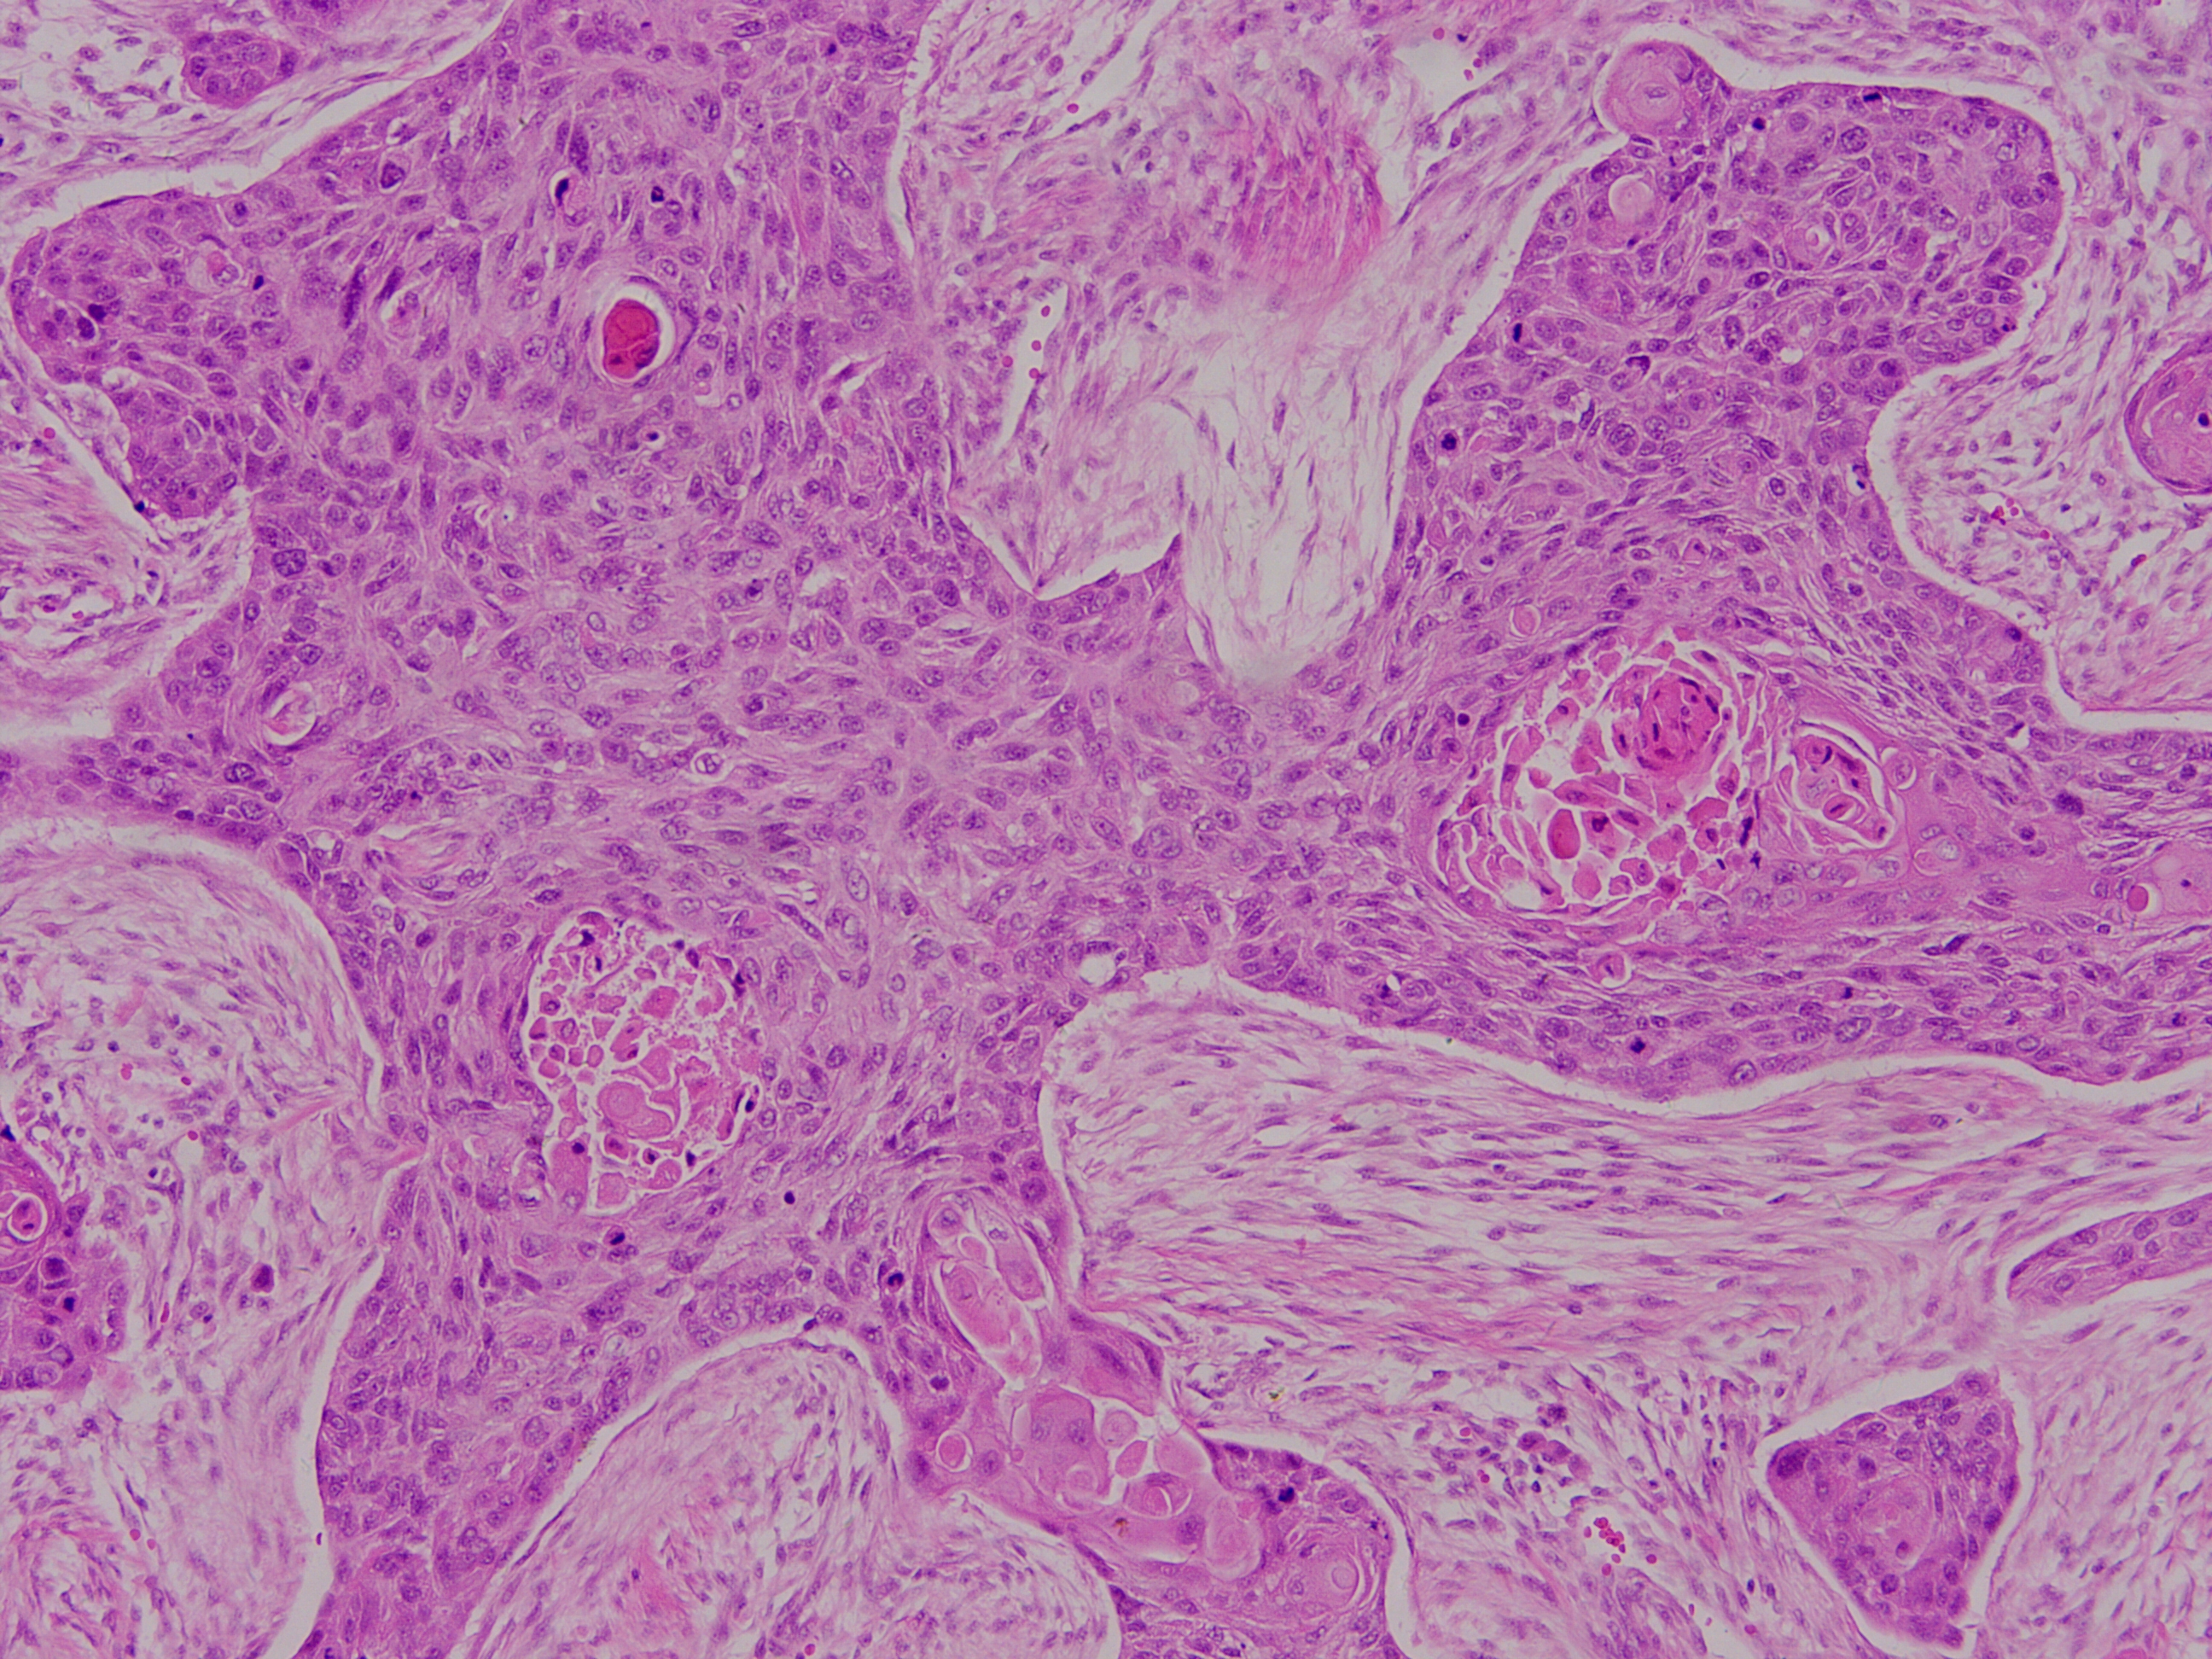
View 1: ×100.
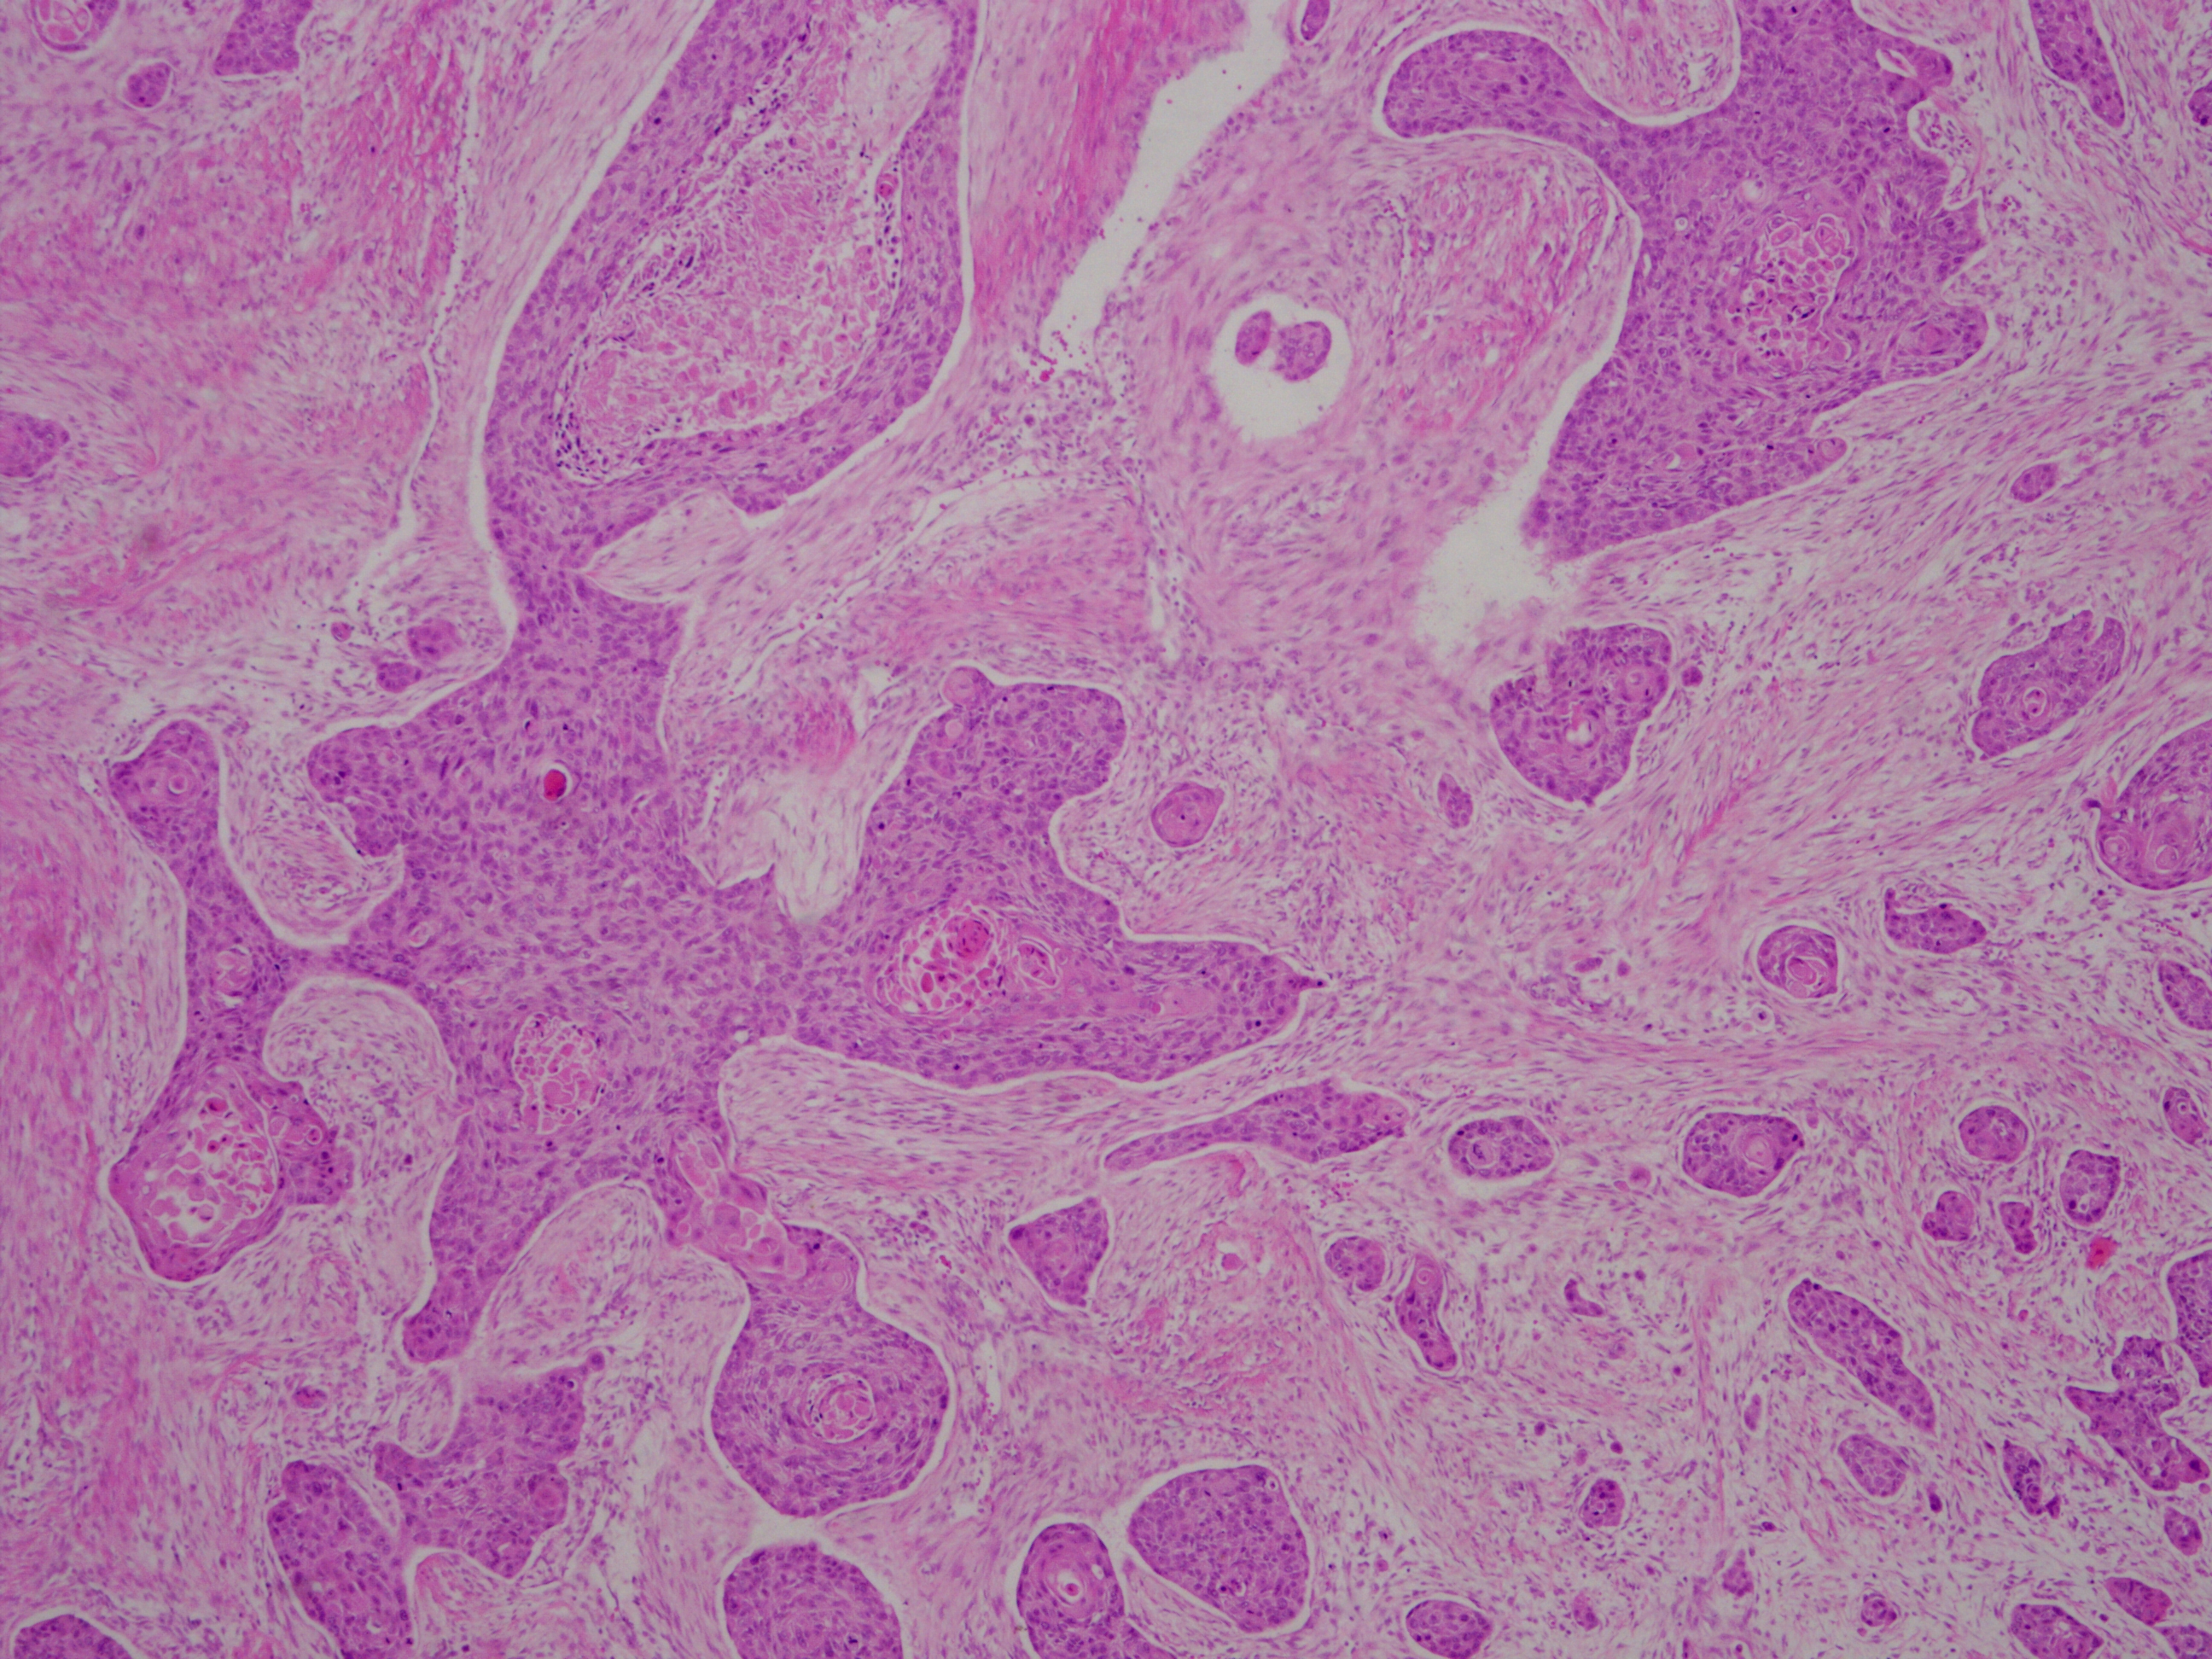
View 2: ×40.
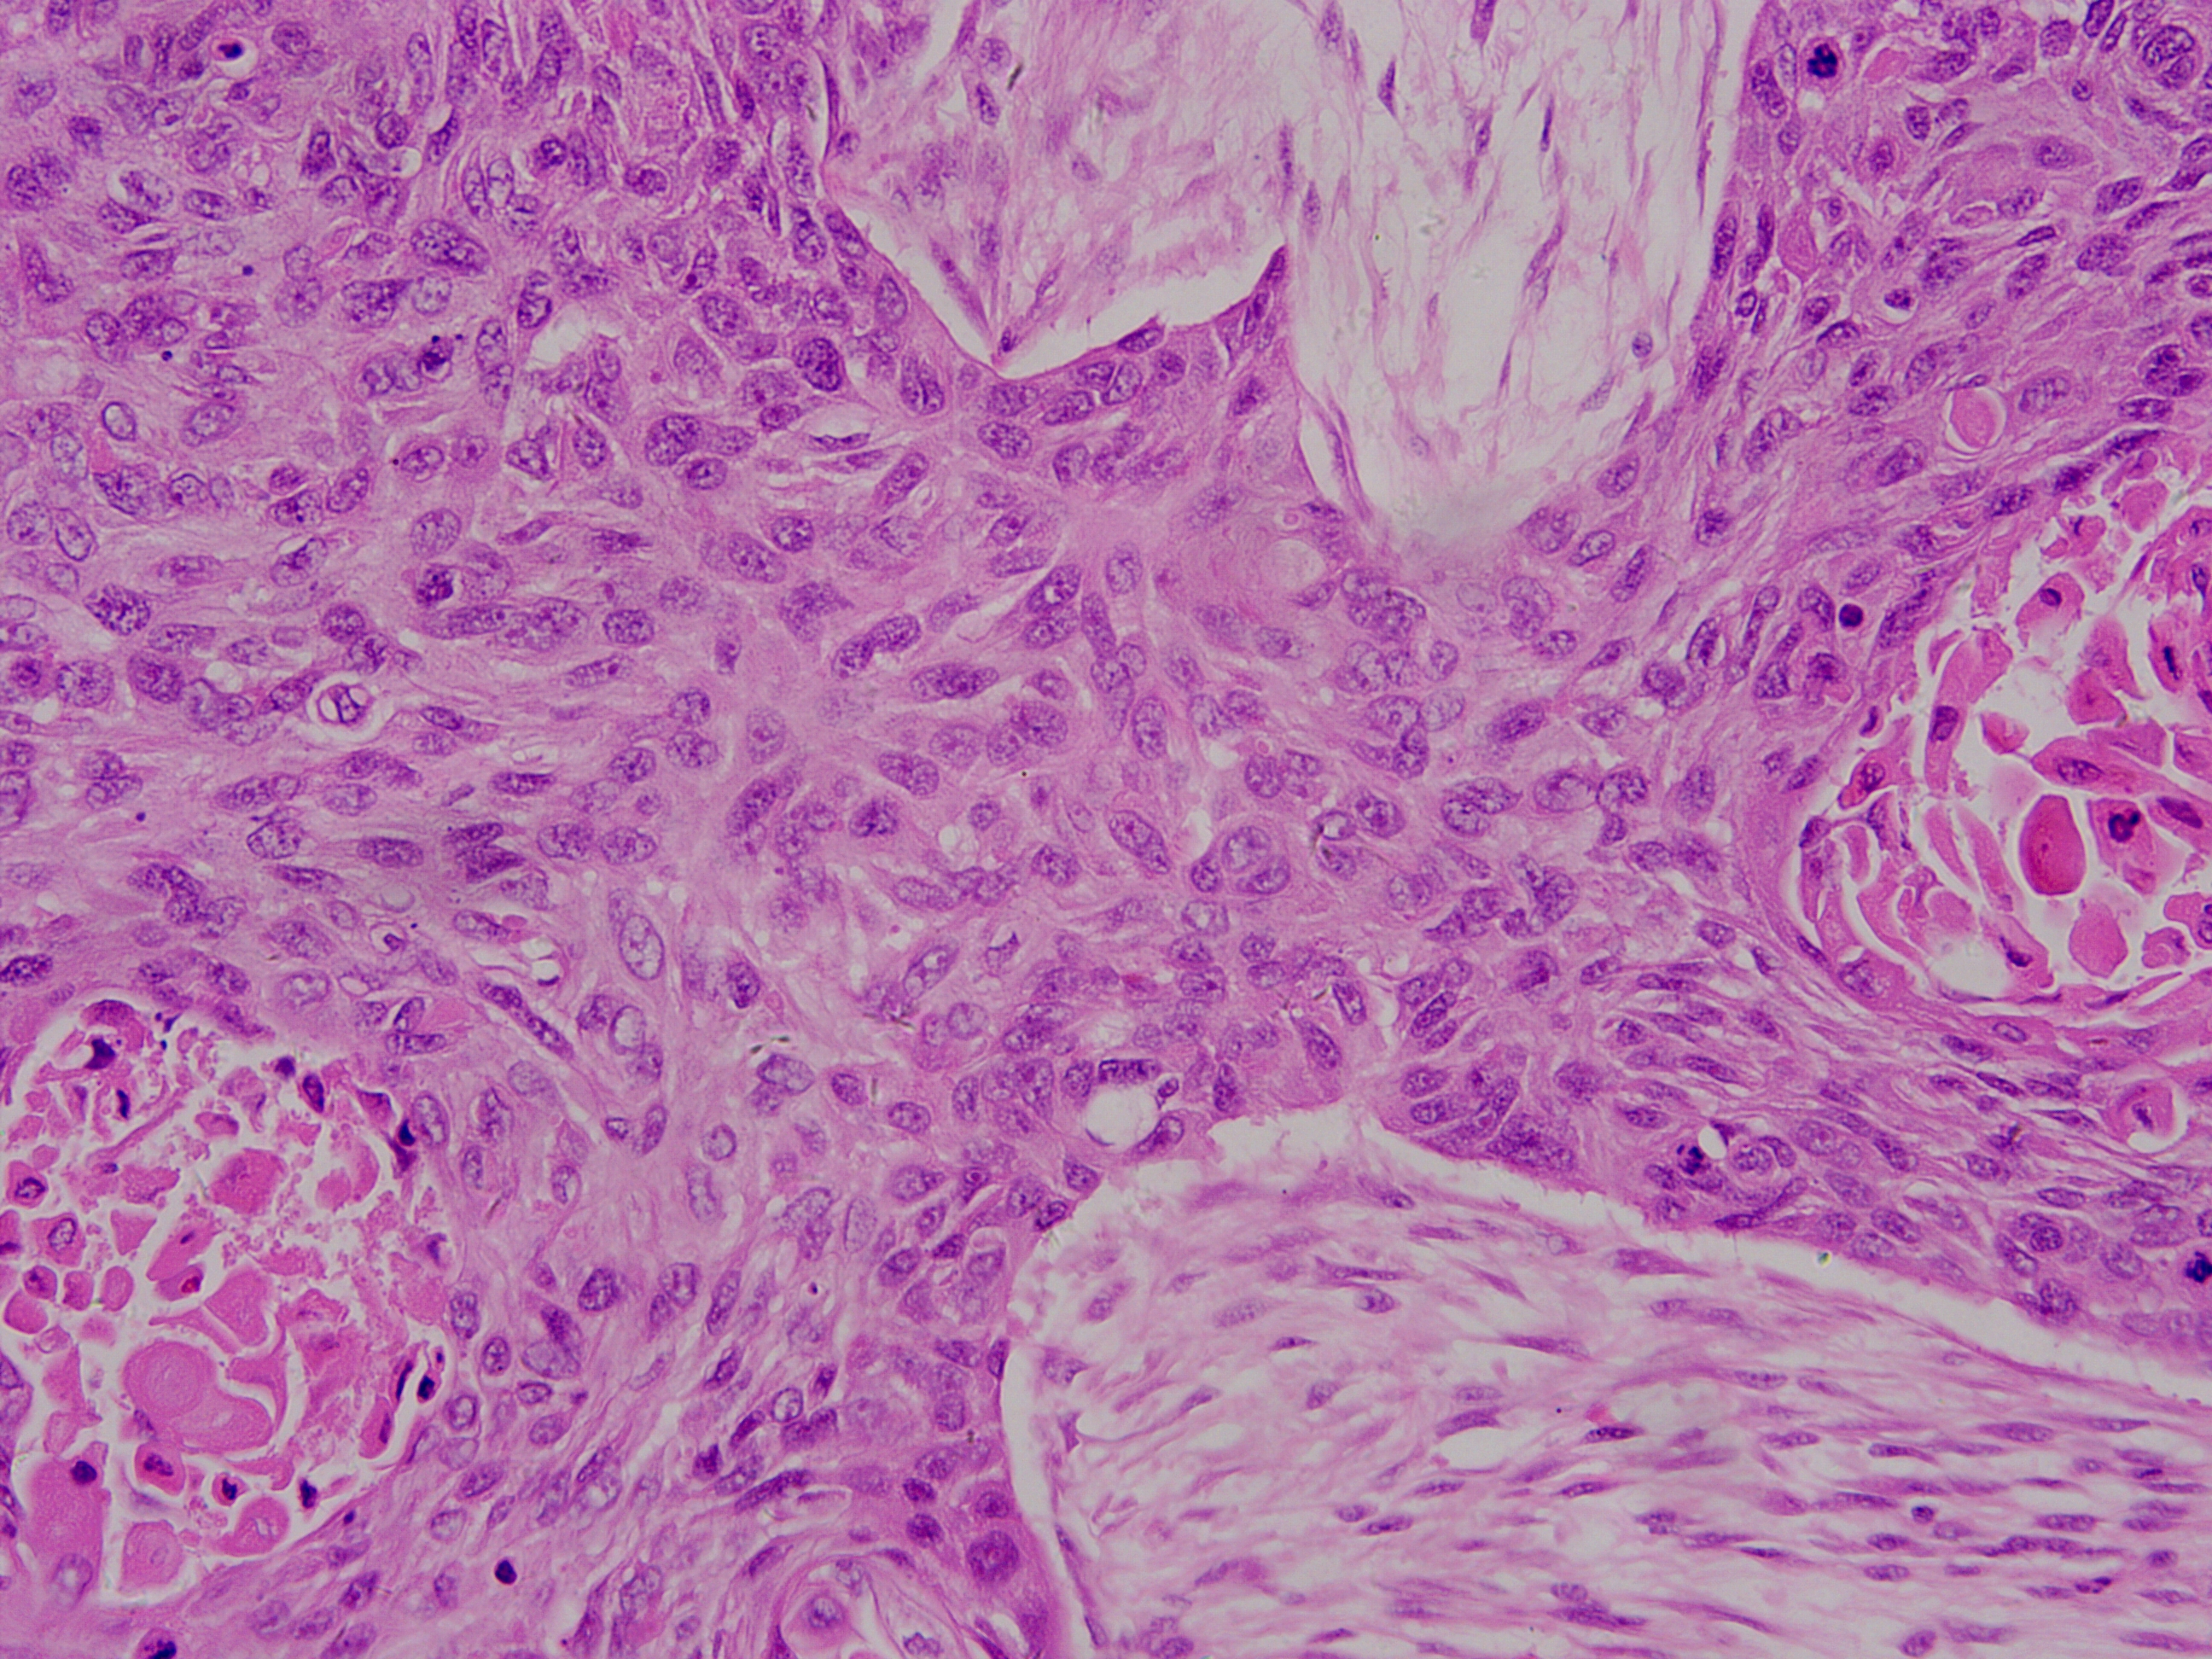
View 3: ×200.
H&E section from the tongue showing the core of the tumor.
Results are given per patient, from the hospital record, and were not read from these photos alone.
{"diagnosis": "squamous cell carcinoma", "differentiation": "moderately differentiated", "recorded_in_chart": {"vascular_invasion": true, "perineural_invasion": false, "lymph_node_metastasis": true, "surgical_margin": "clear of tumor"}}